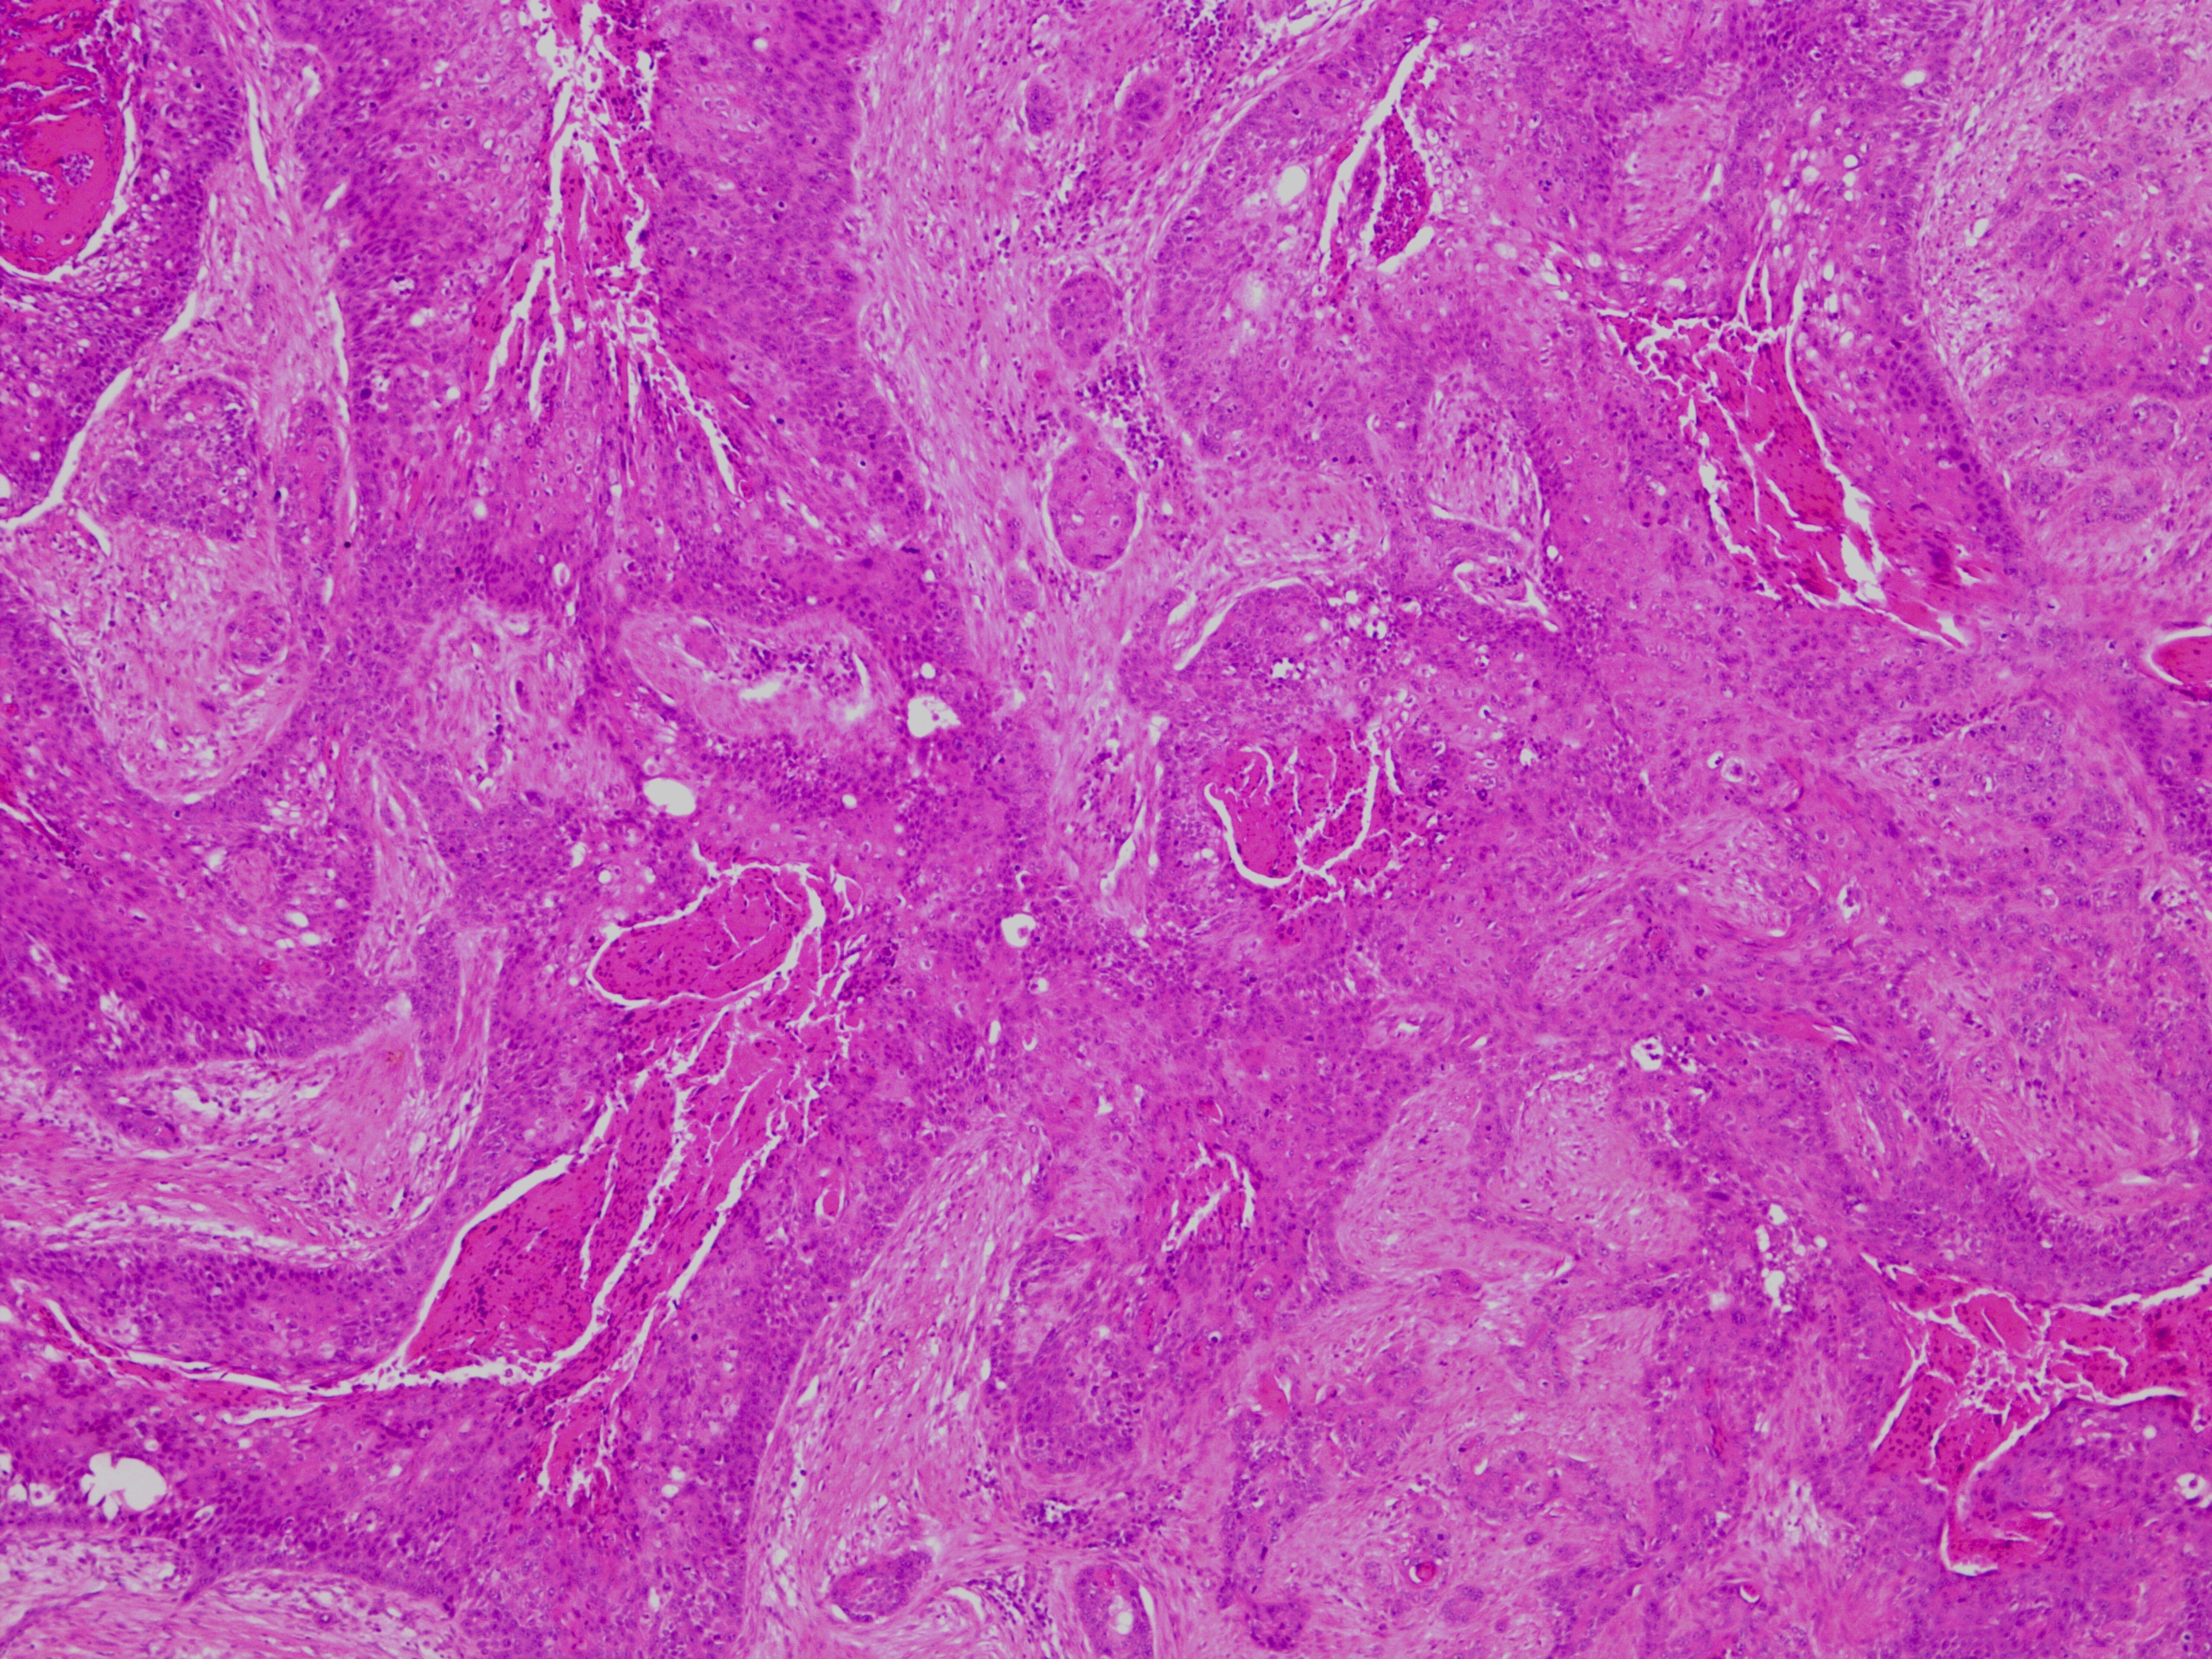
View 1: total magnification 40×.
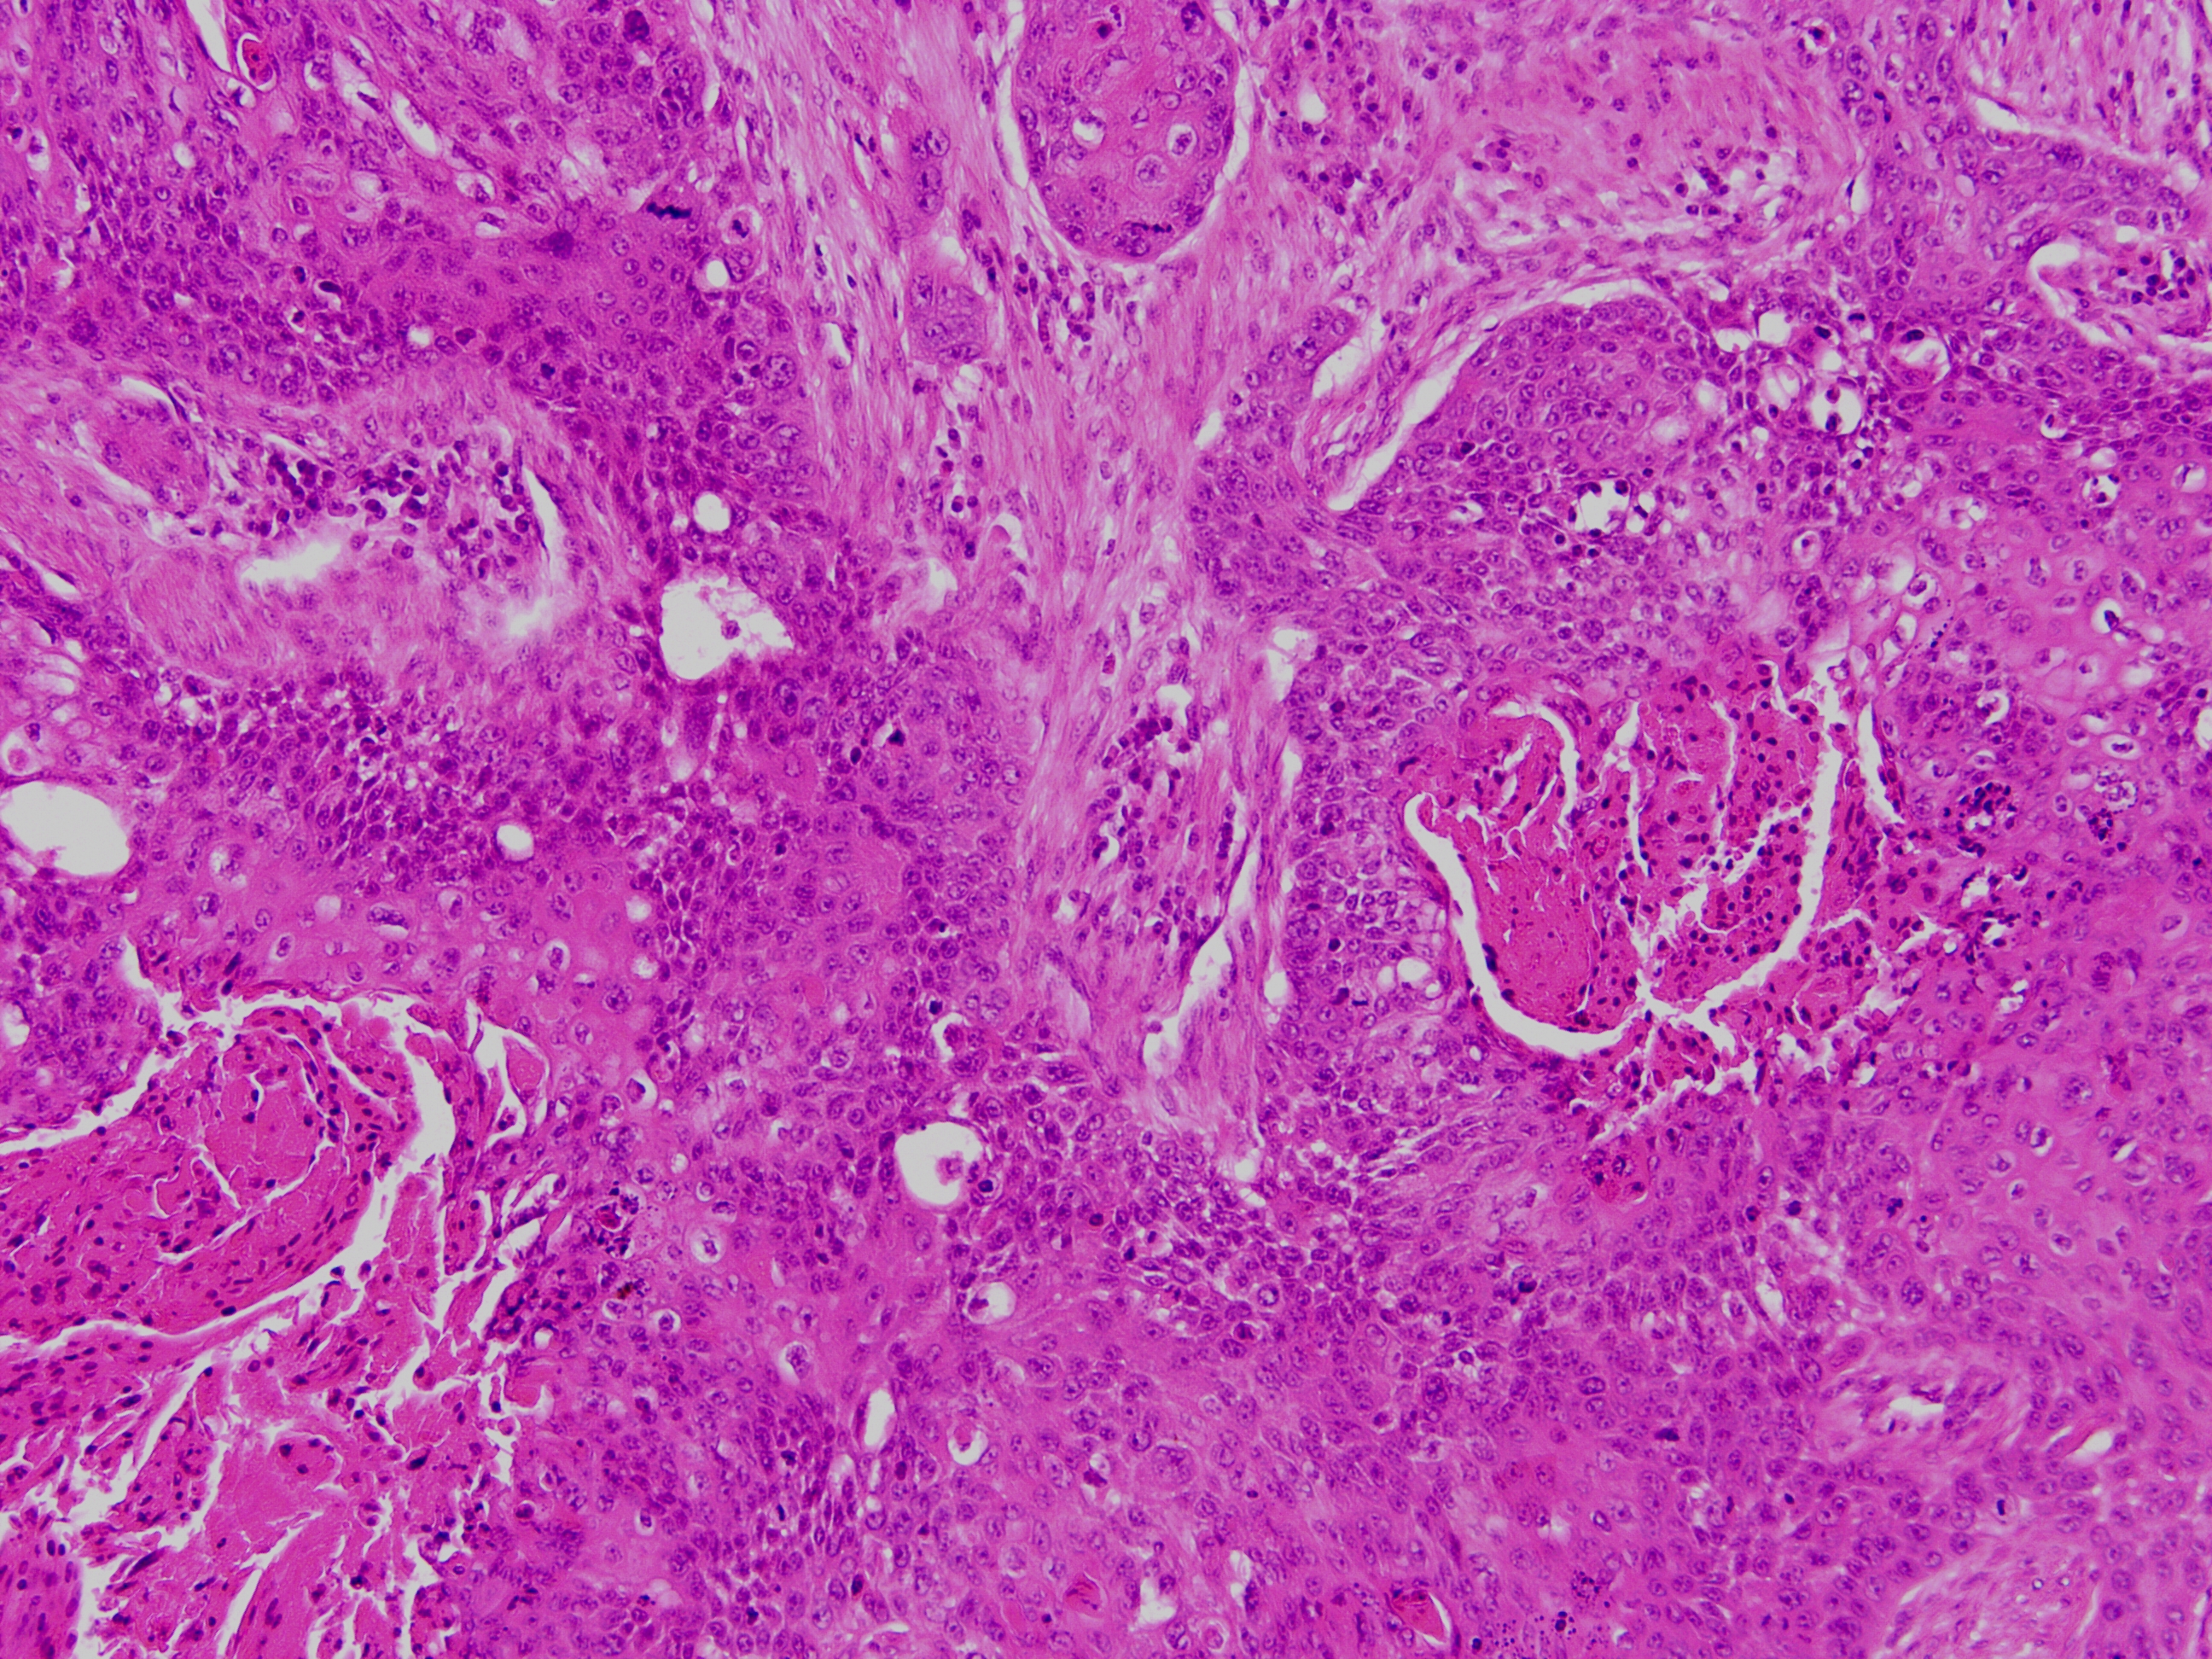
View 2: total magnification 100×.
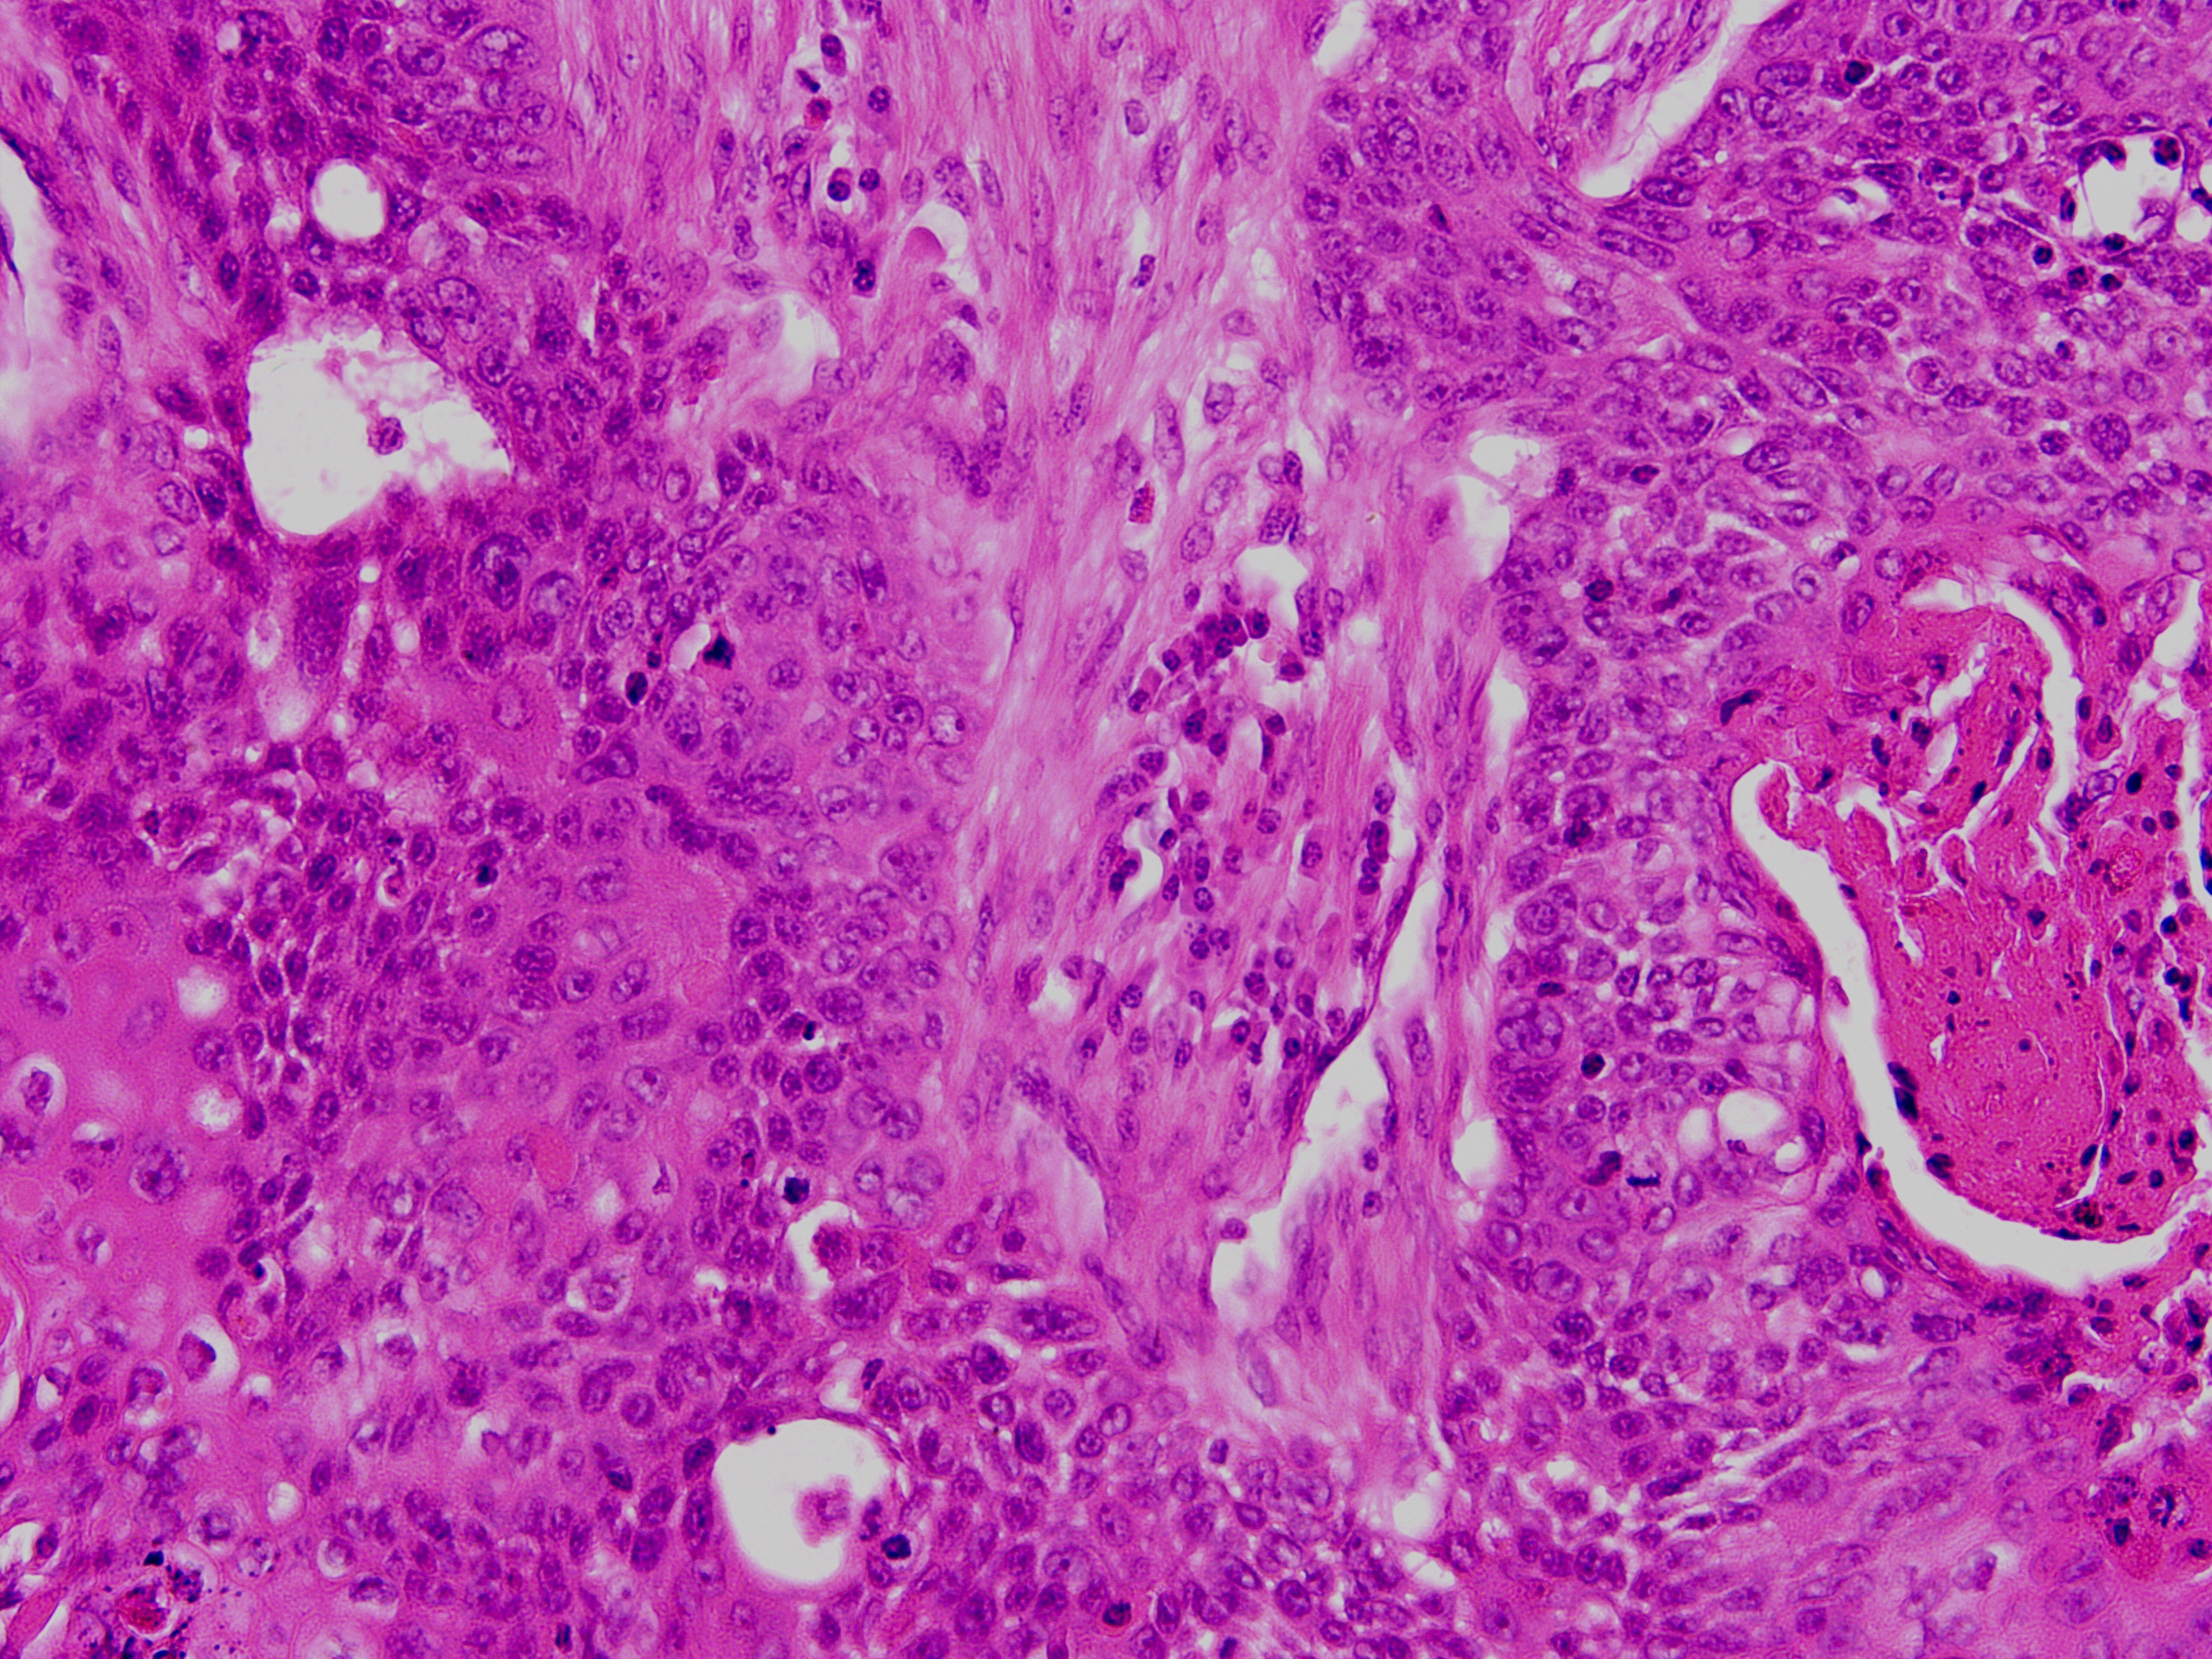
View 3: total magnification 200×.
Light microscopy, hematoxylin and eosin stain, tissue from the floor of the mouth. In view is the tumor core.
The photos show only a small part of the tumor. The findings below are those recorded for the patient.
{"diagnosis": "oral squamous cell carcinoma", "differentiation": "moderately differentiated", "recorded_in_chart": {"vascular_invasion": false, "perineural_invasion": false, "lymph_node_metastasis": true, "surgical_margin": "clear of tumor"}}